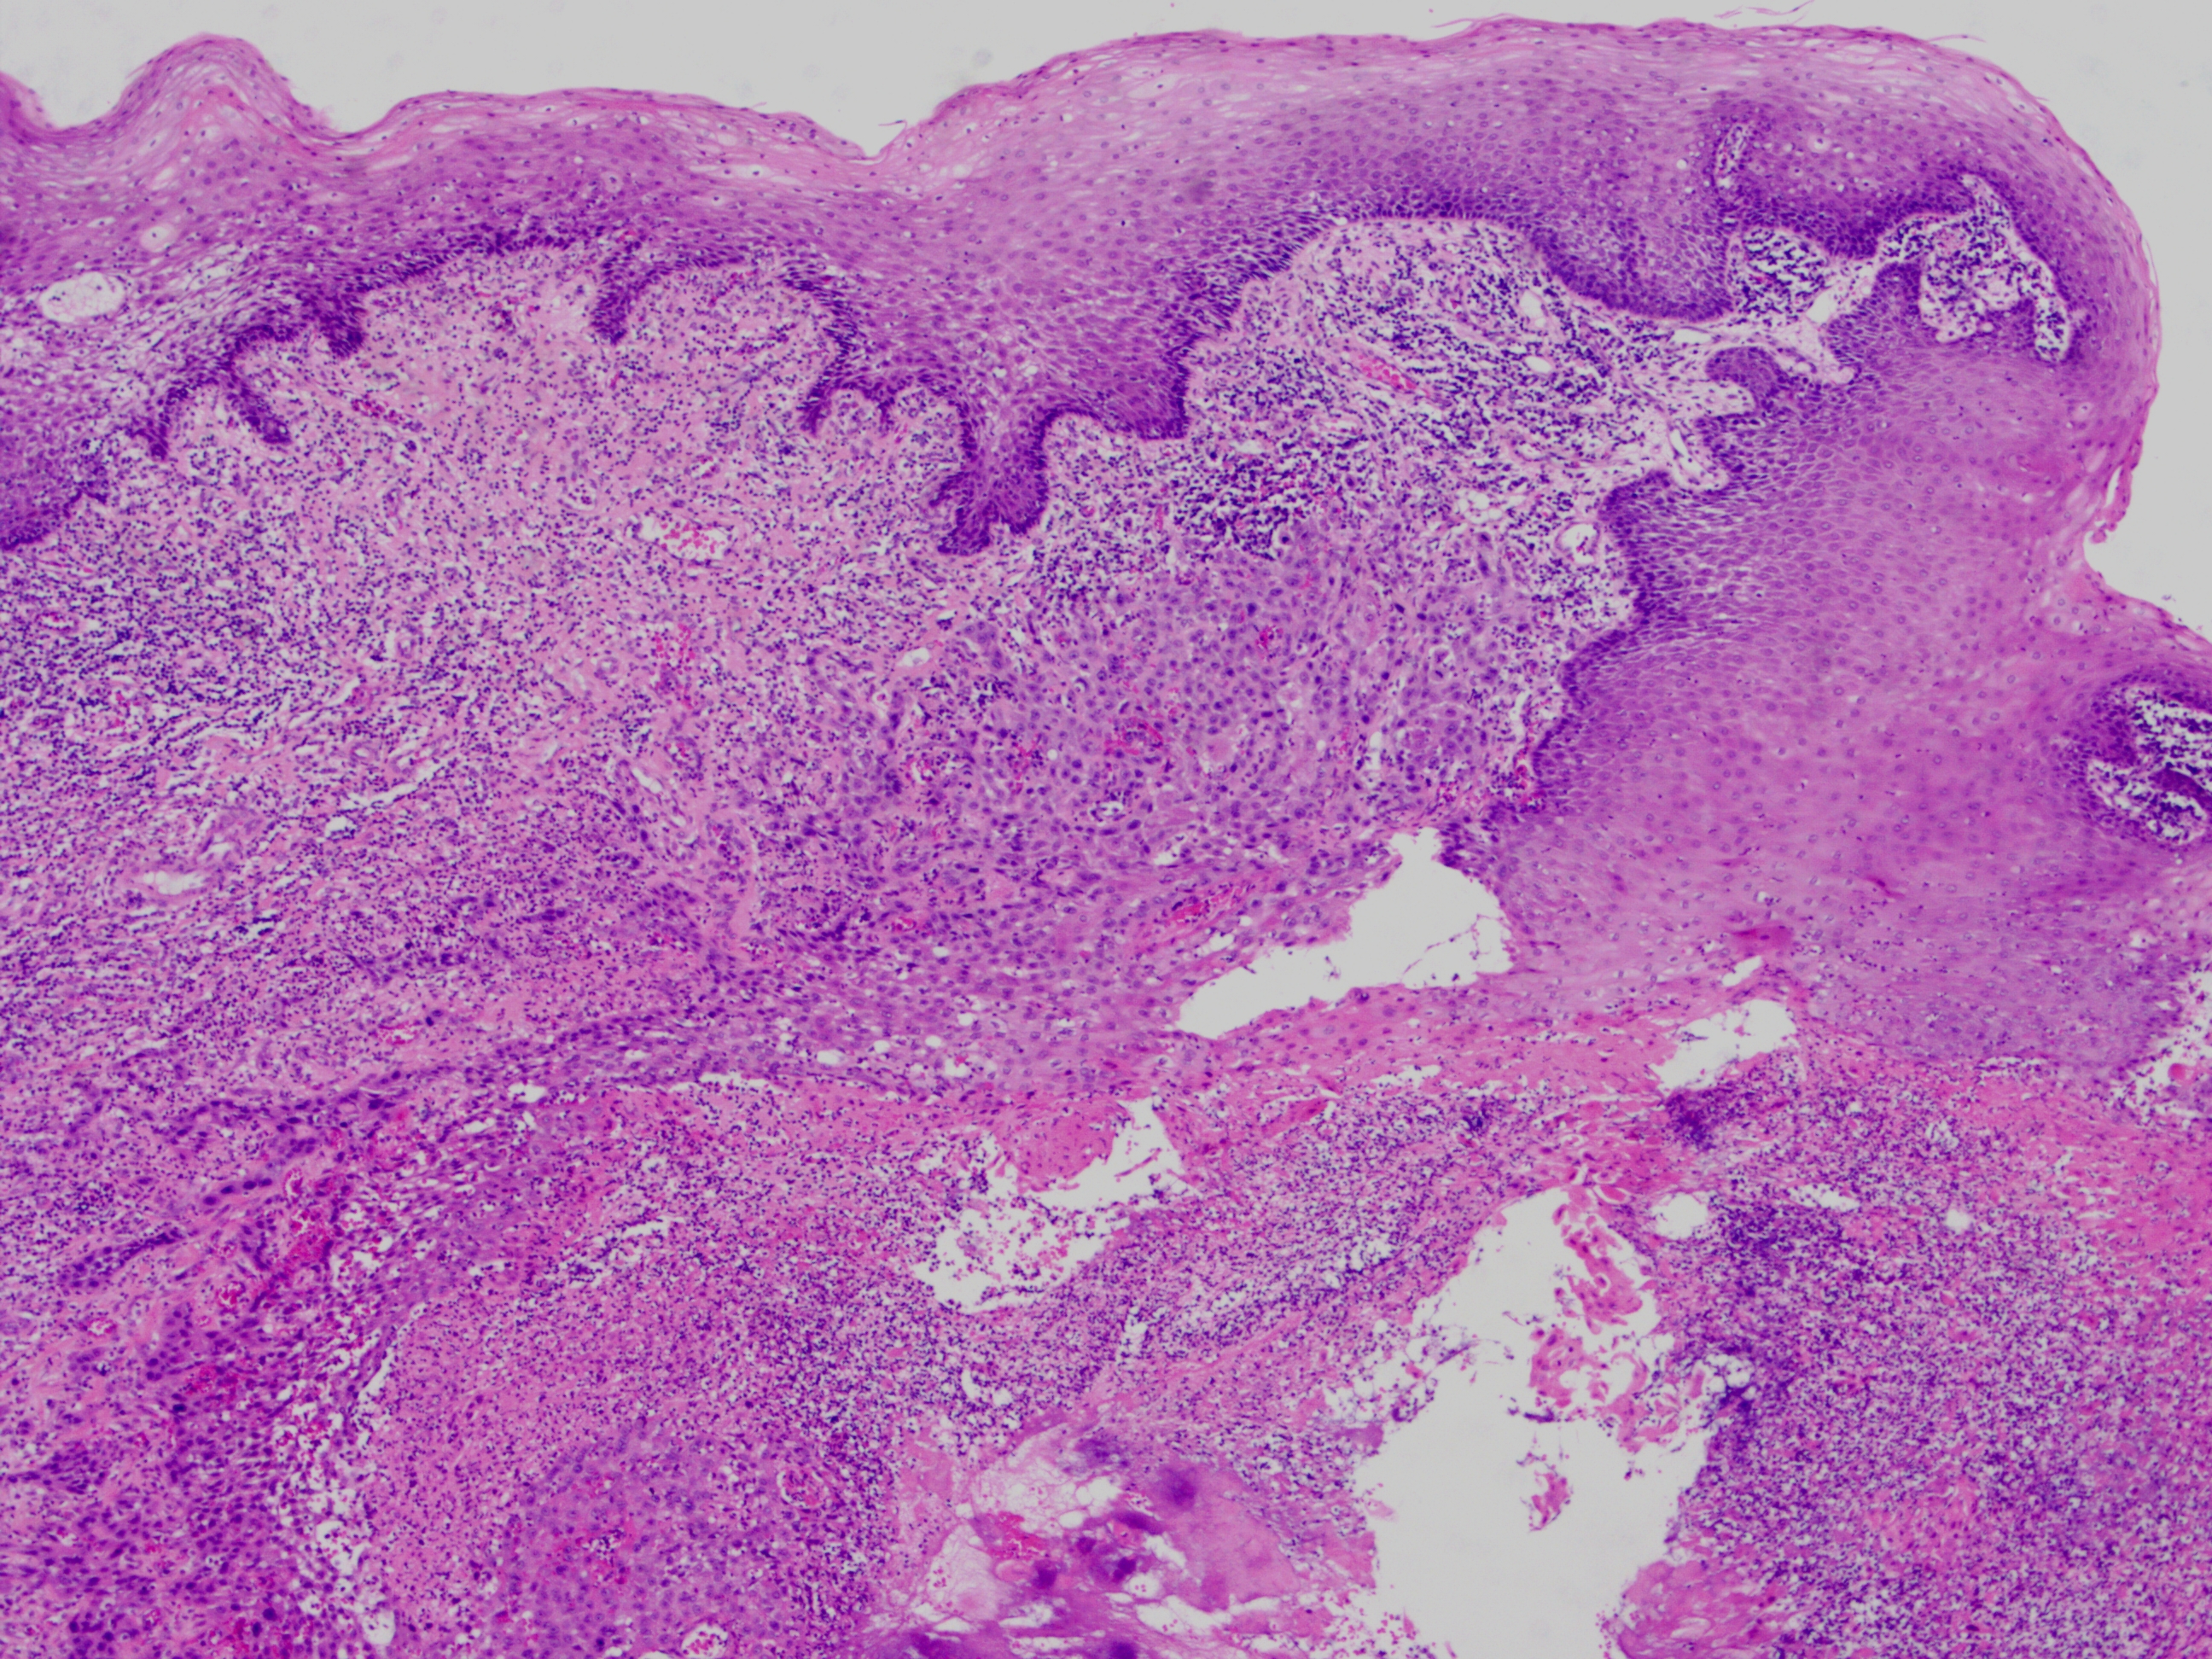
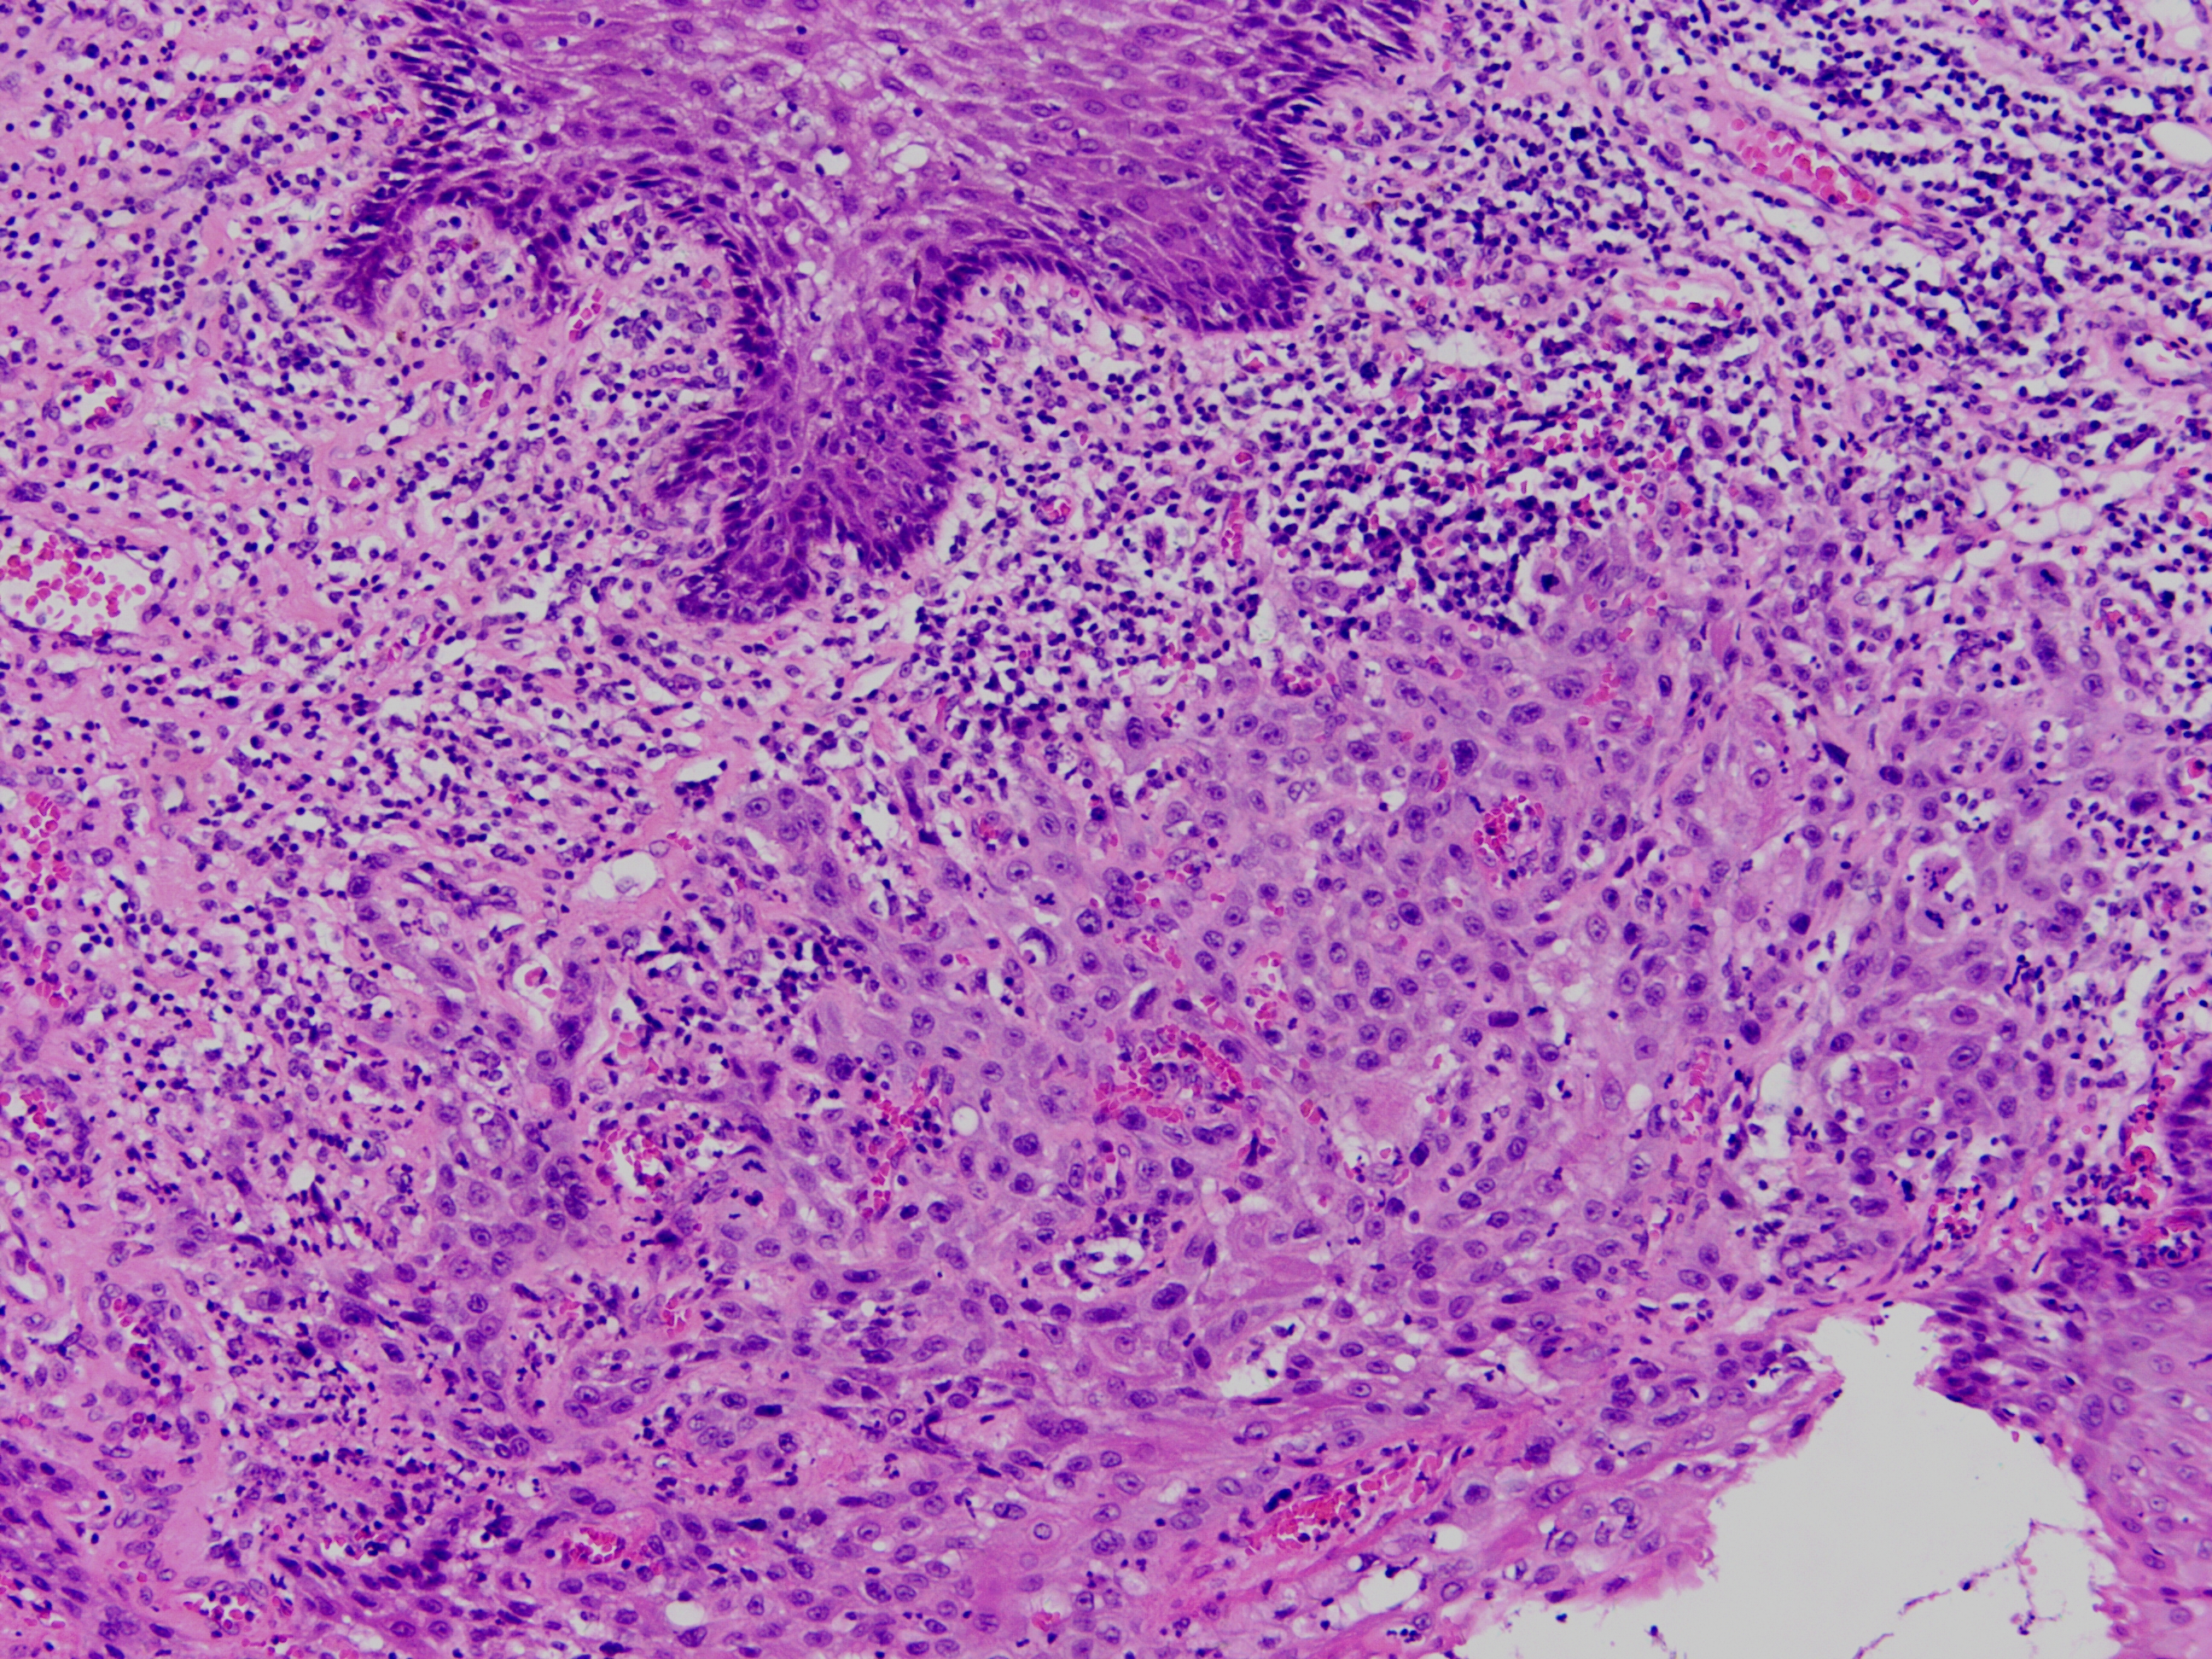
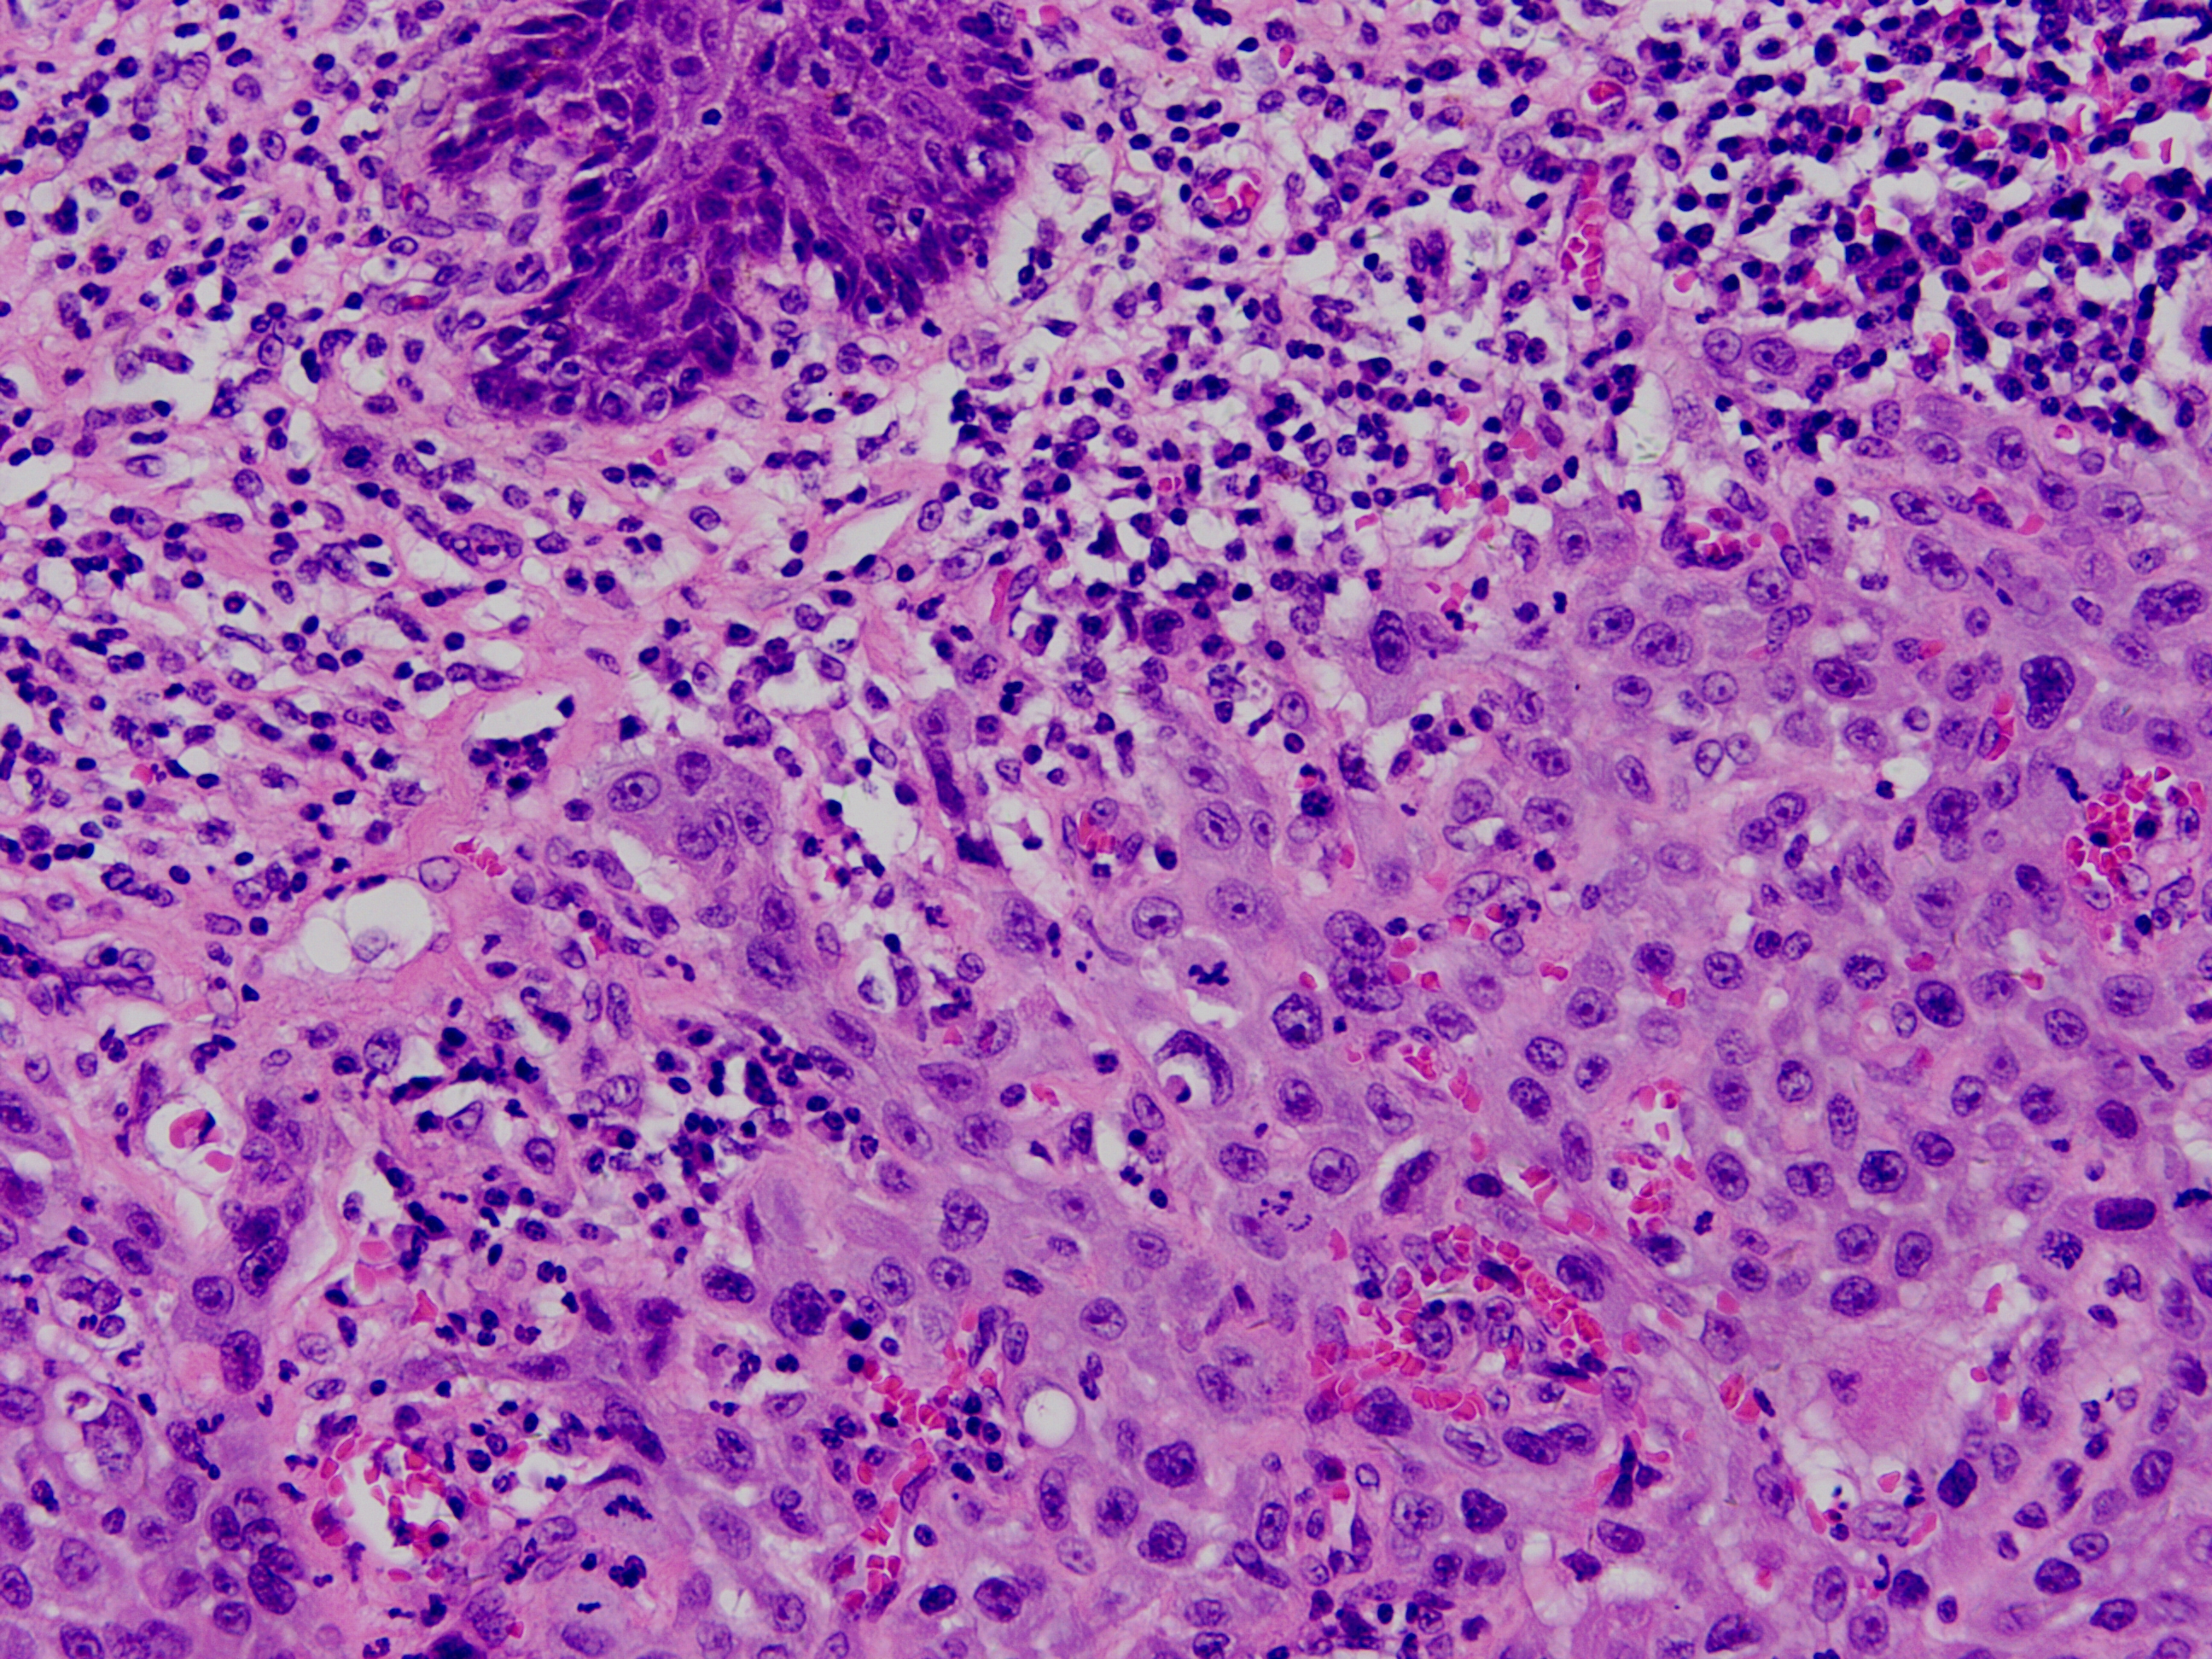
Histology of a lesion of the tongue (H&E). The pathologist photographed the tumor with objectives of 4×, 10× and 20×, in that order.
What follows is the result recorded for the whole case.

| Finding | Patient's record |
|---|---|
| Diagnosis | oral squamous cell carcinoma |
| Histologic grade | poorly differentiated |